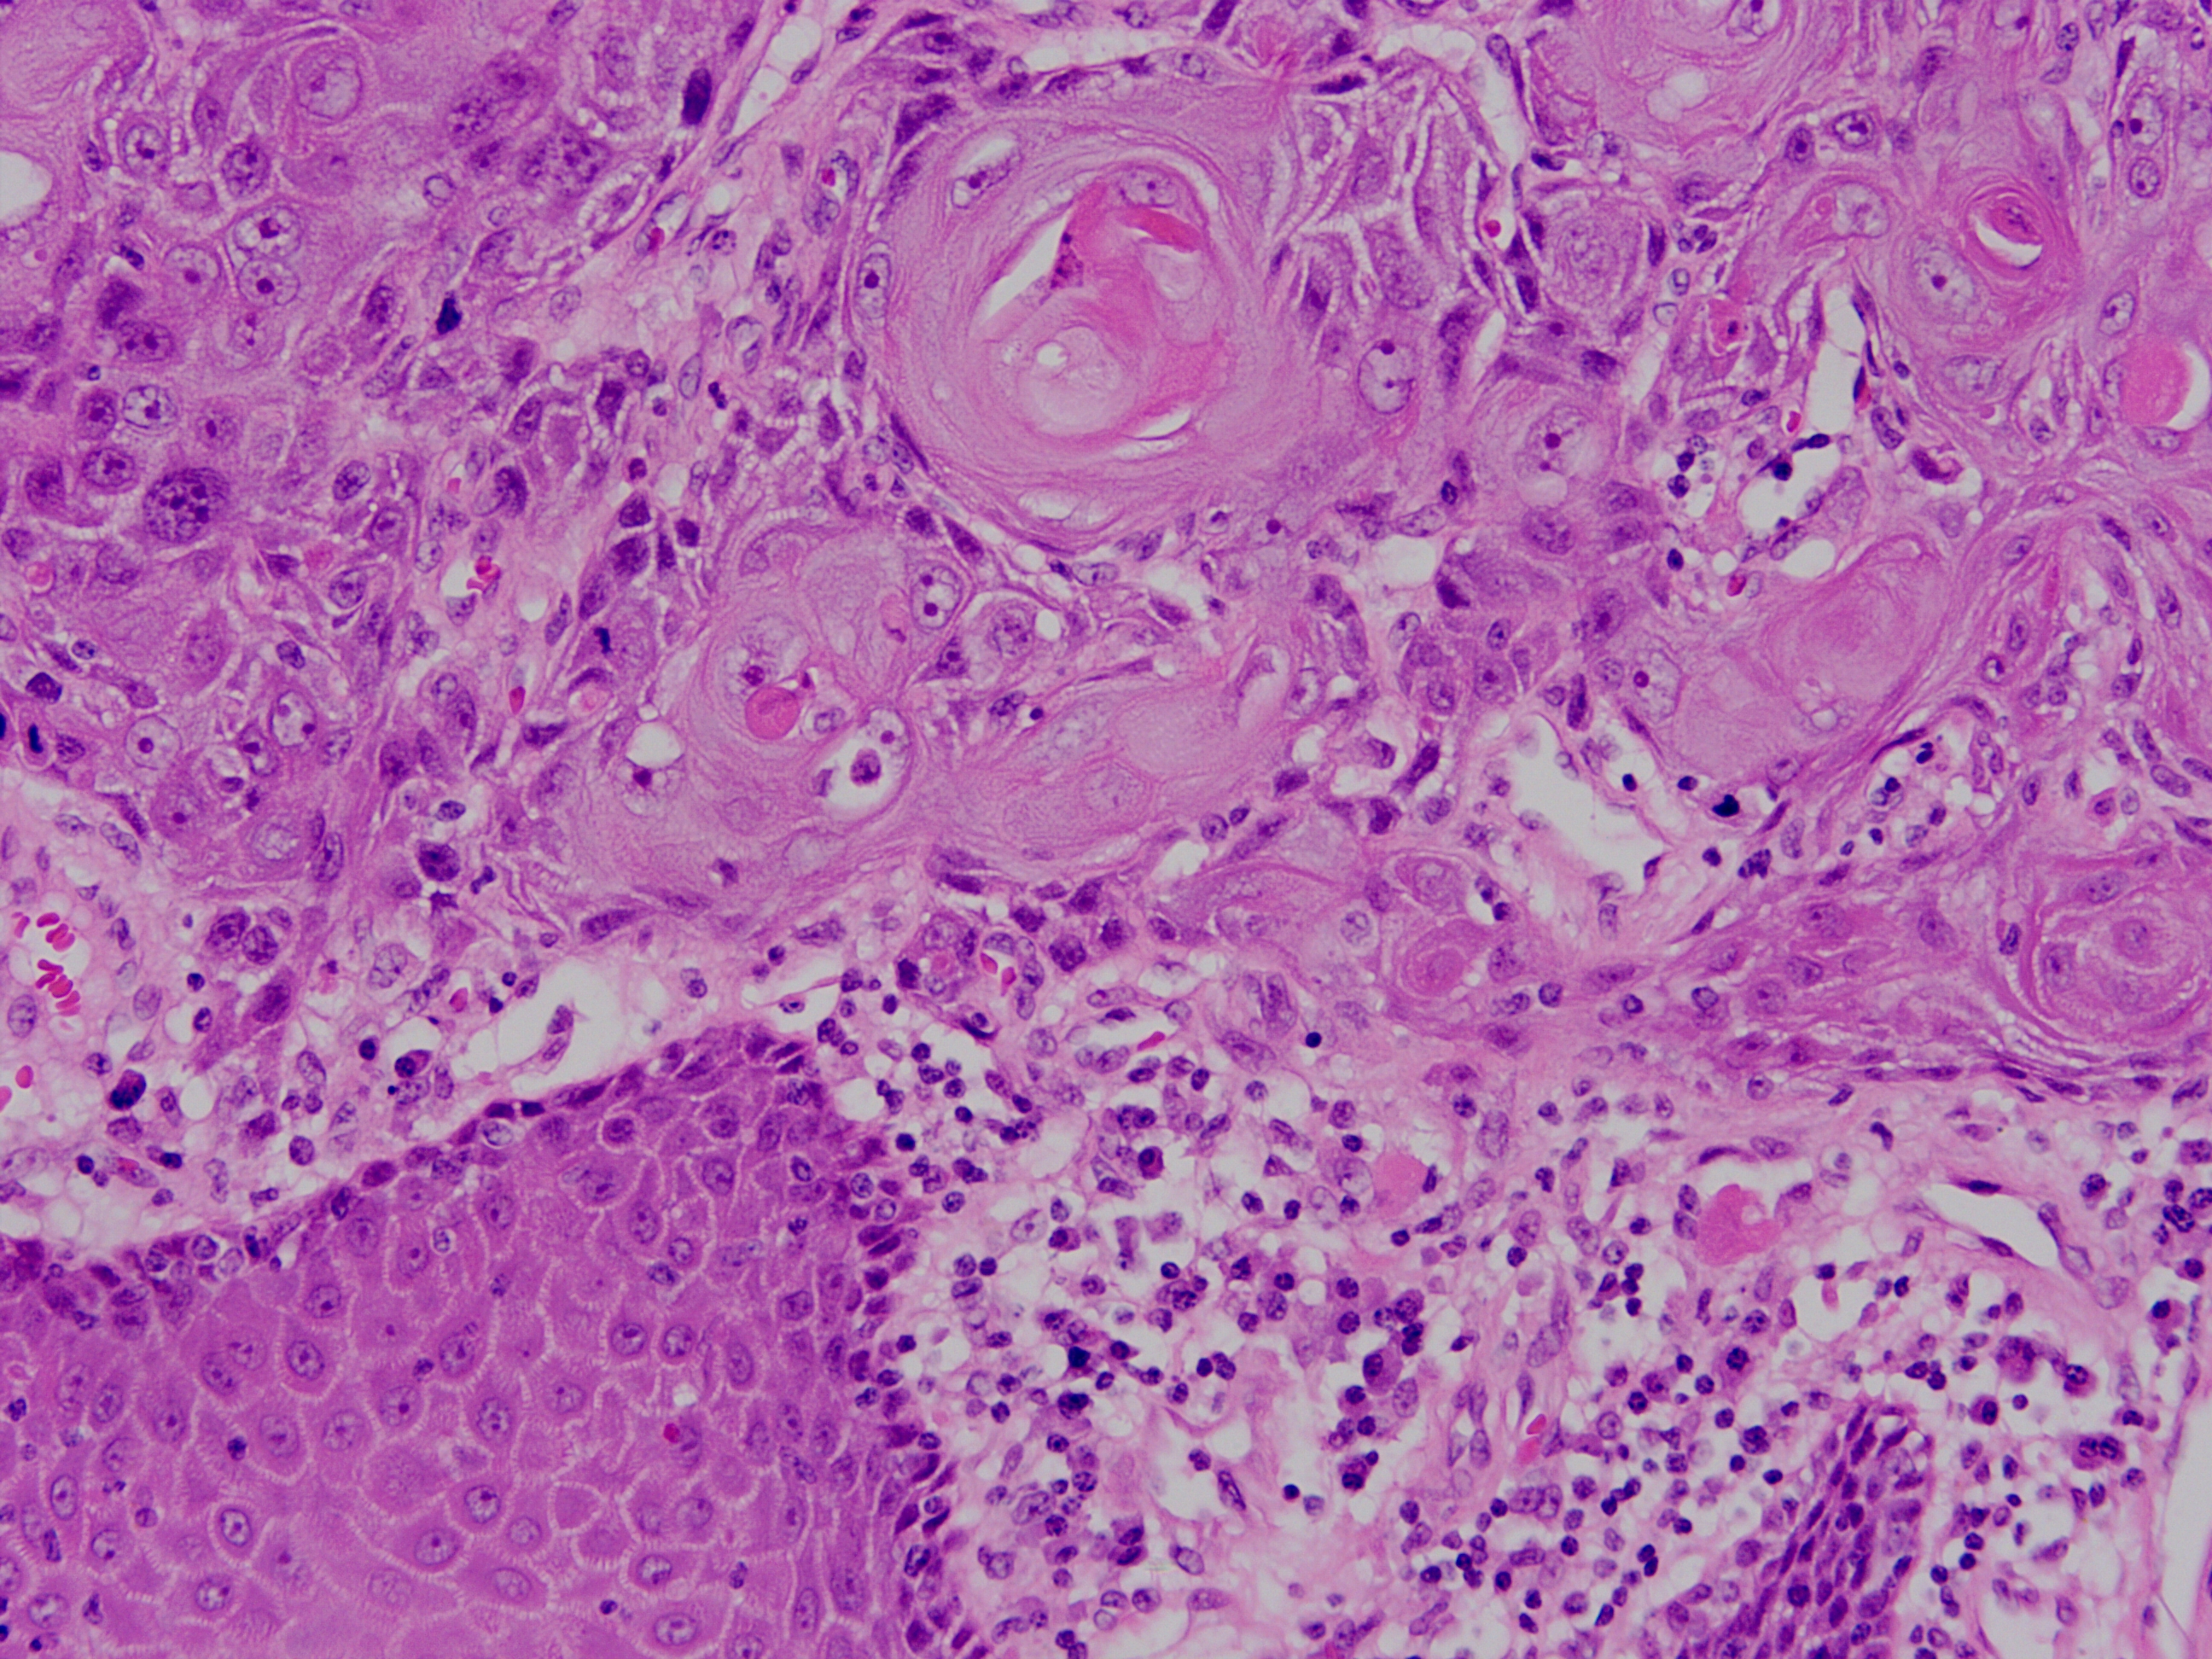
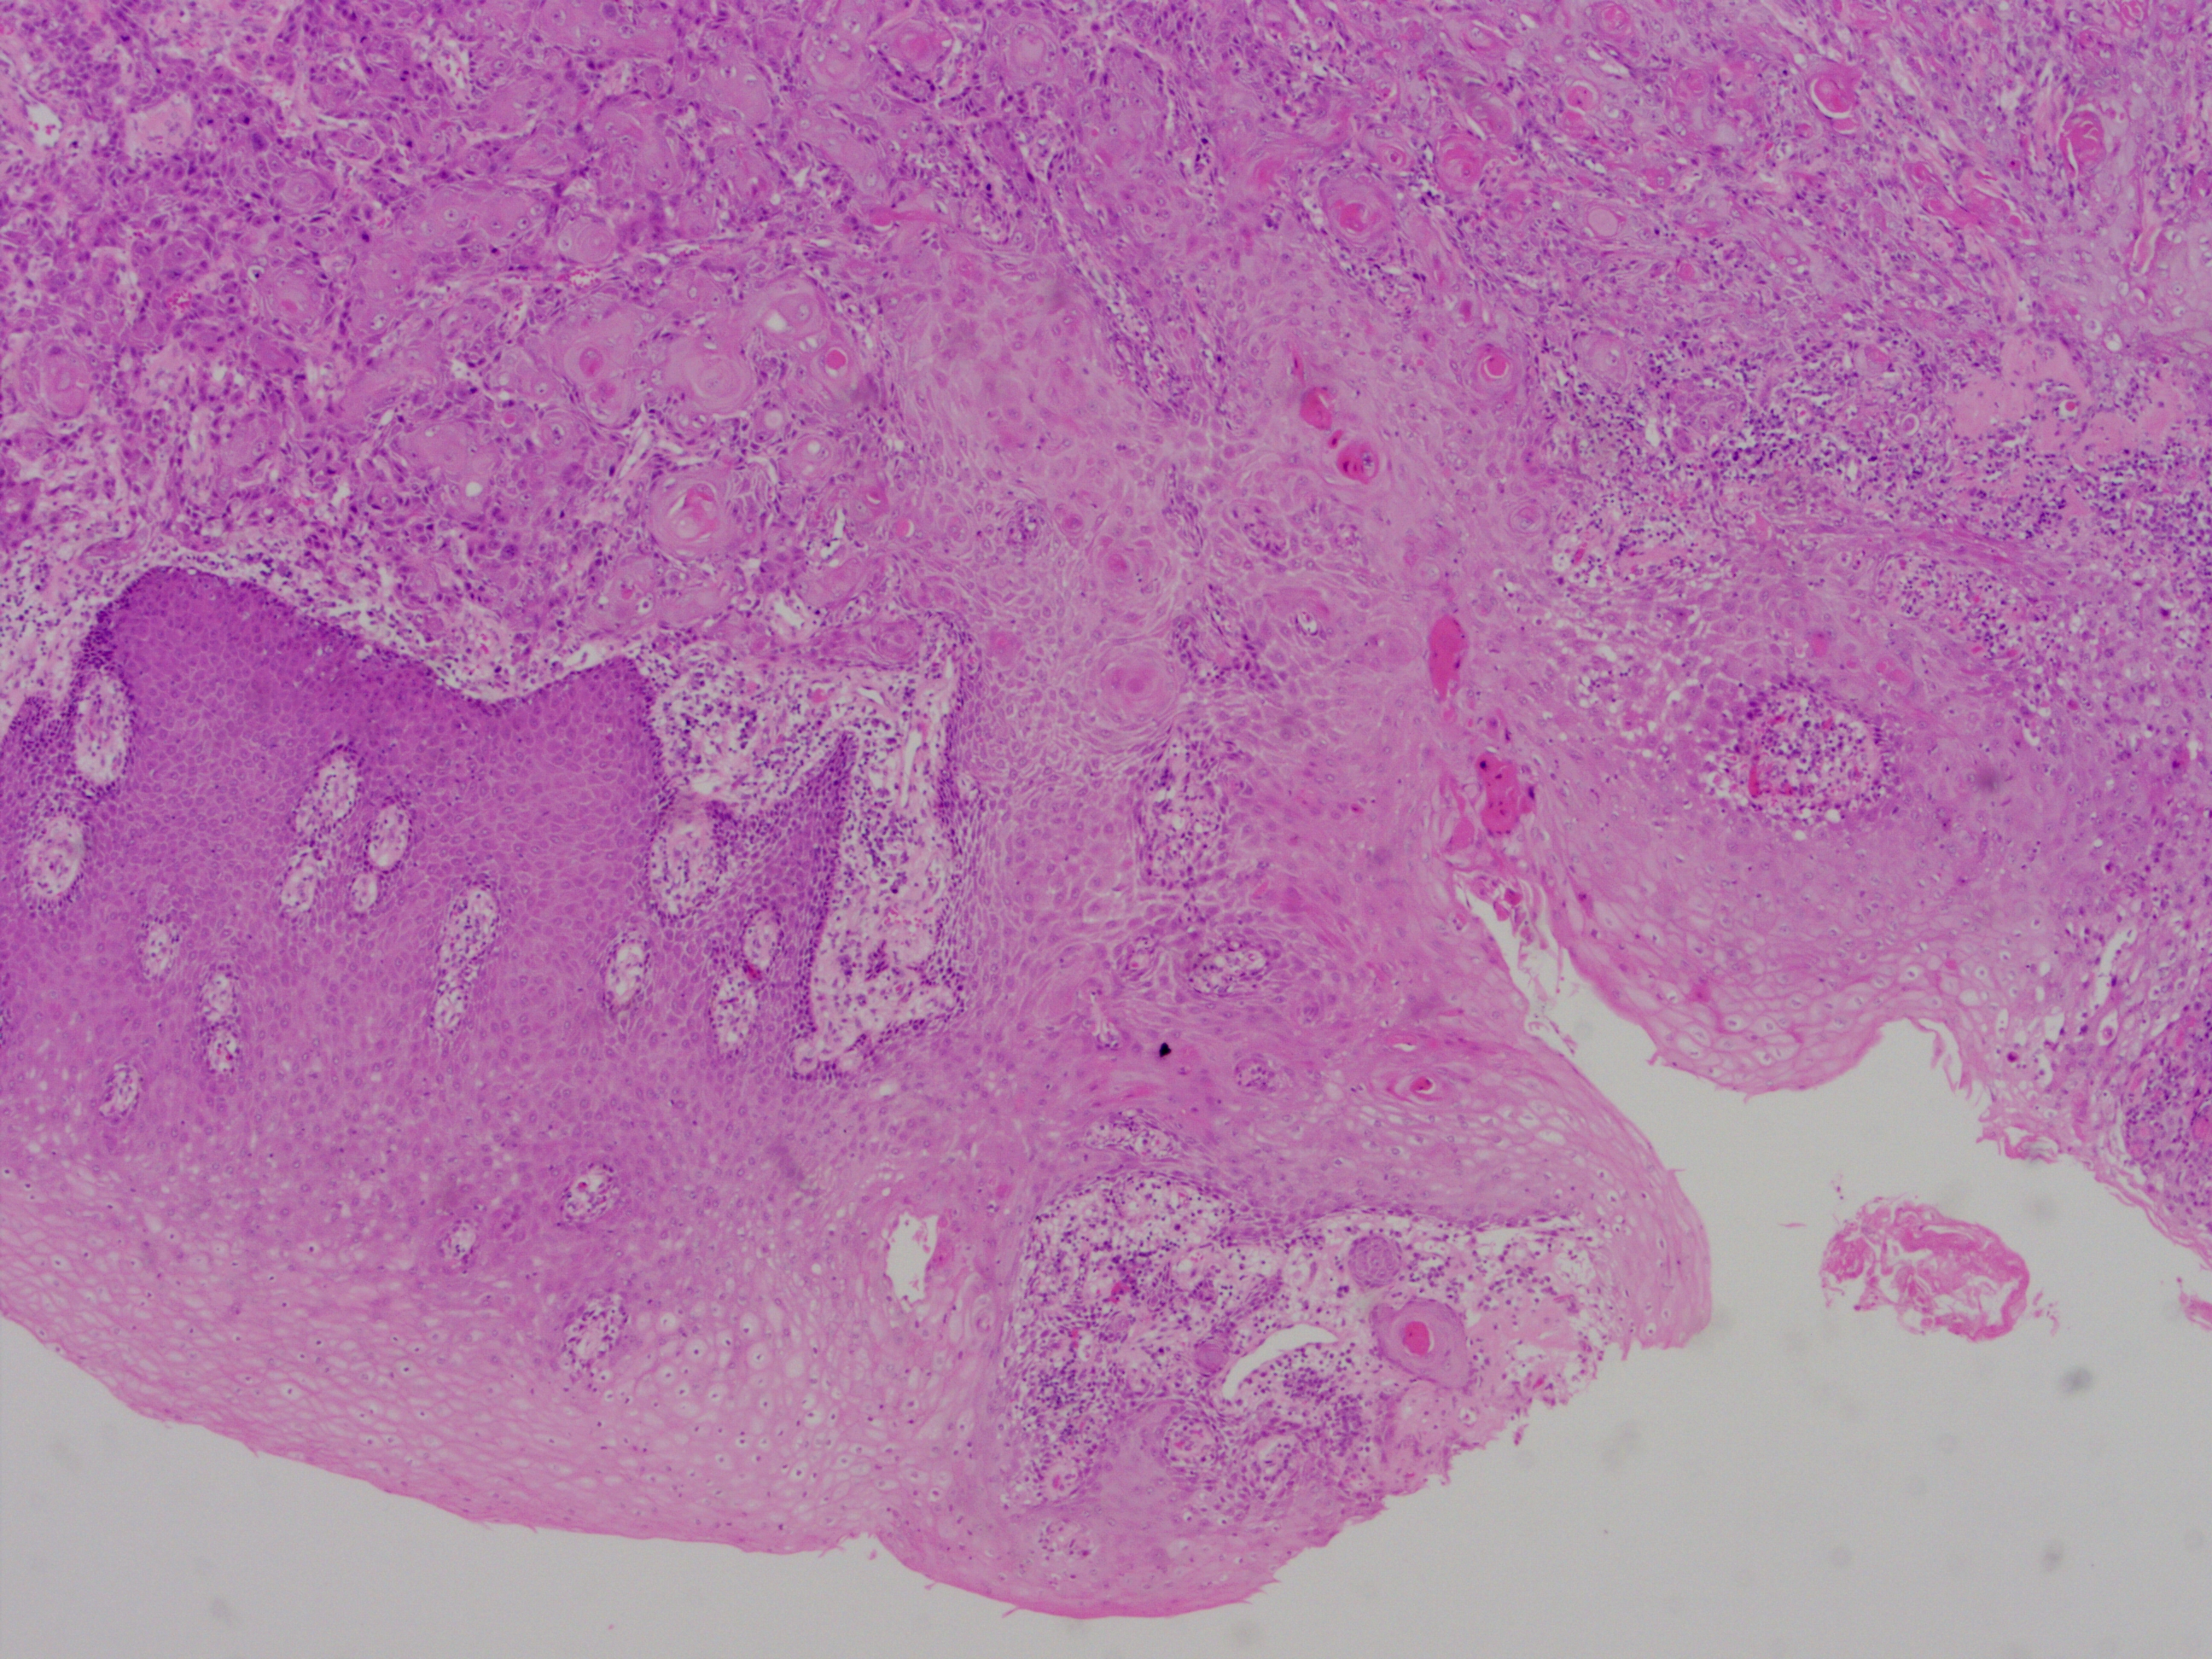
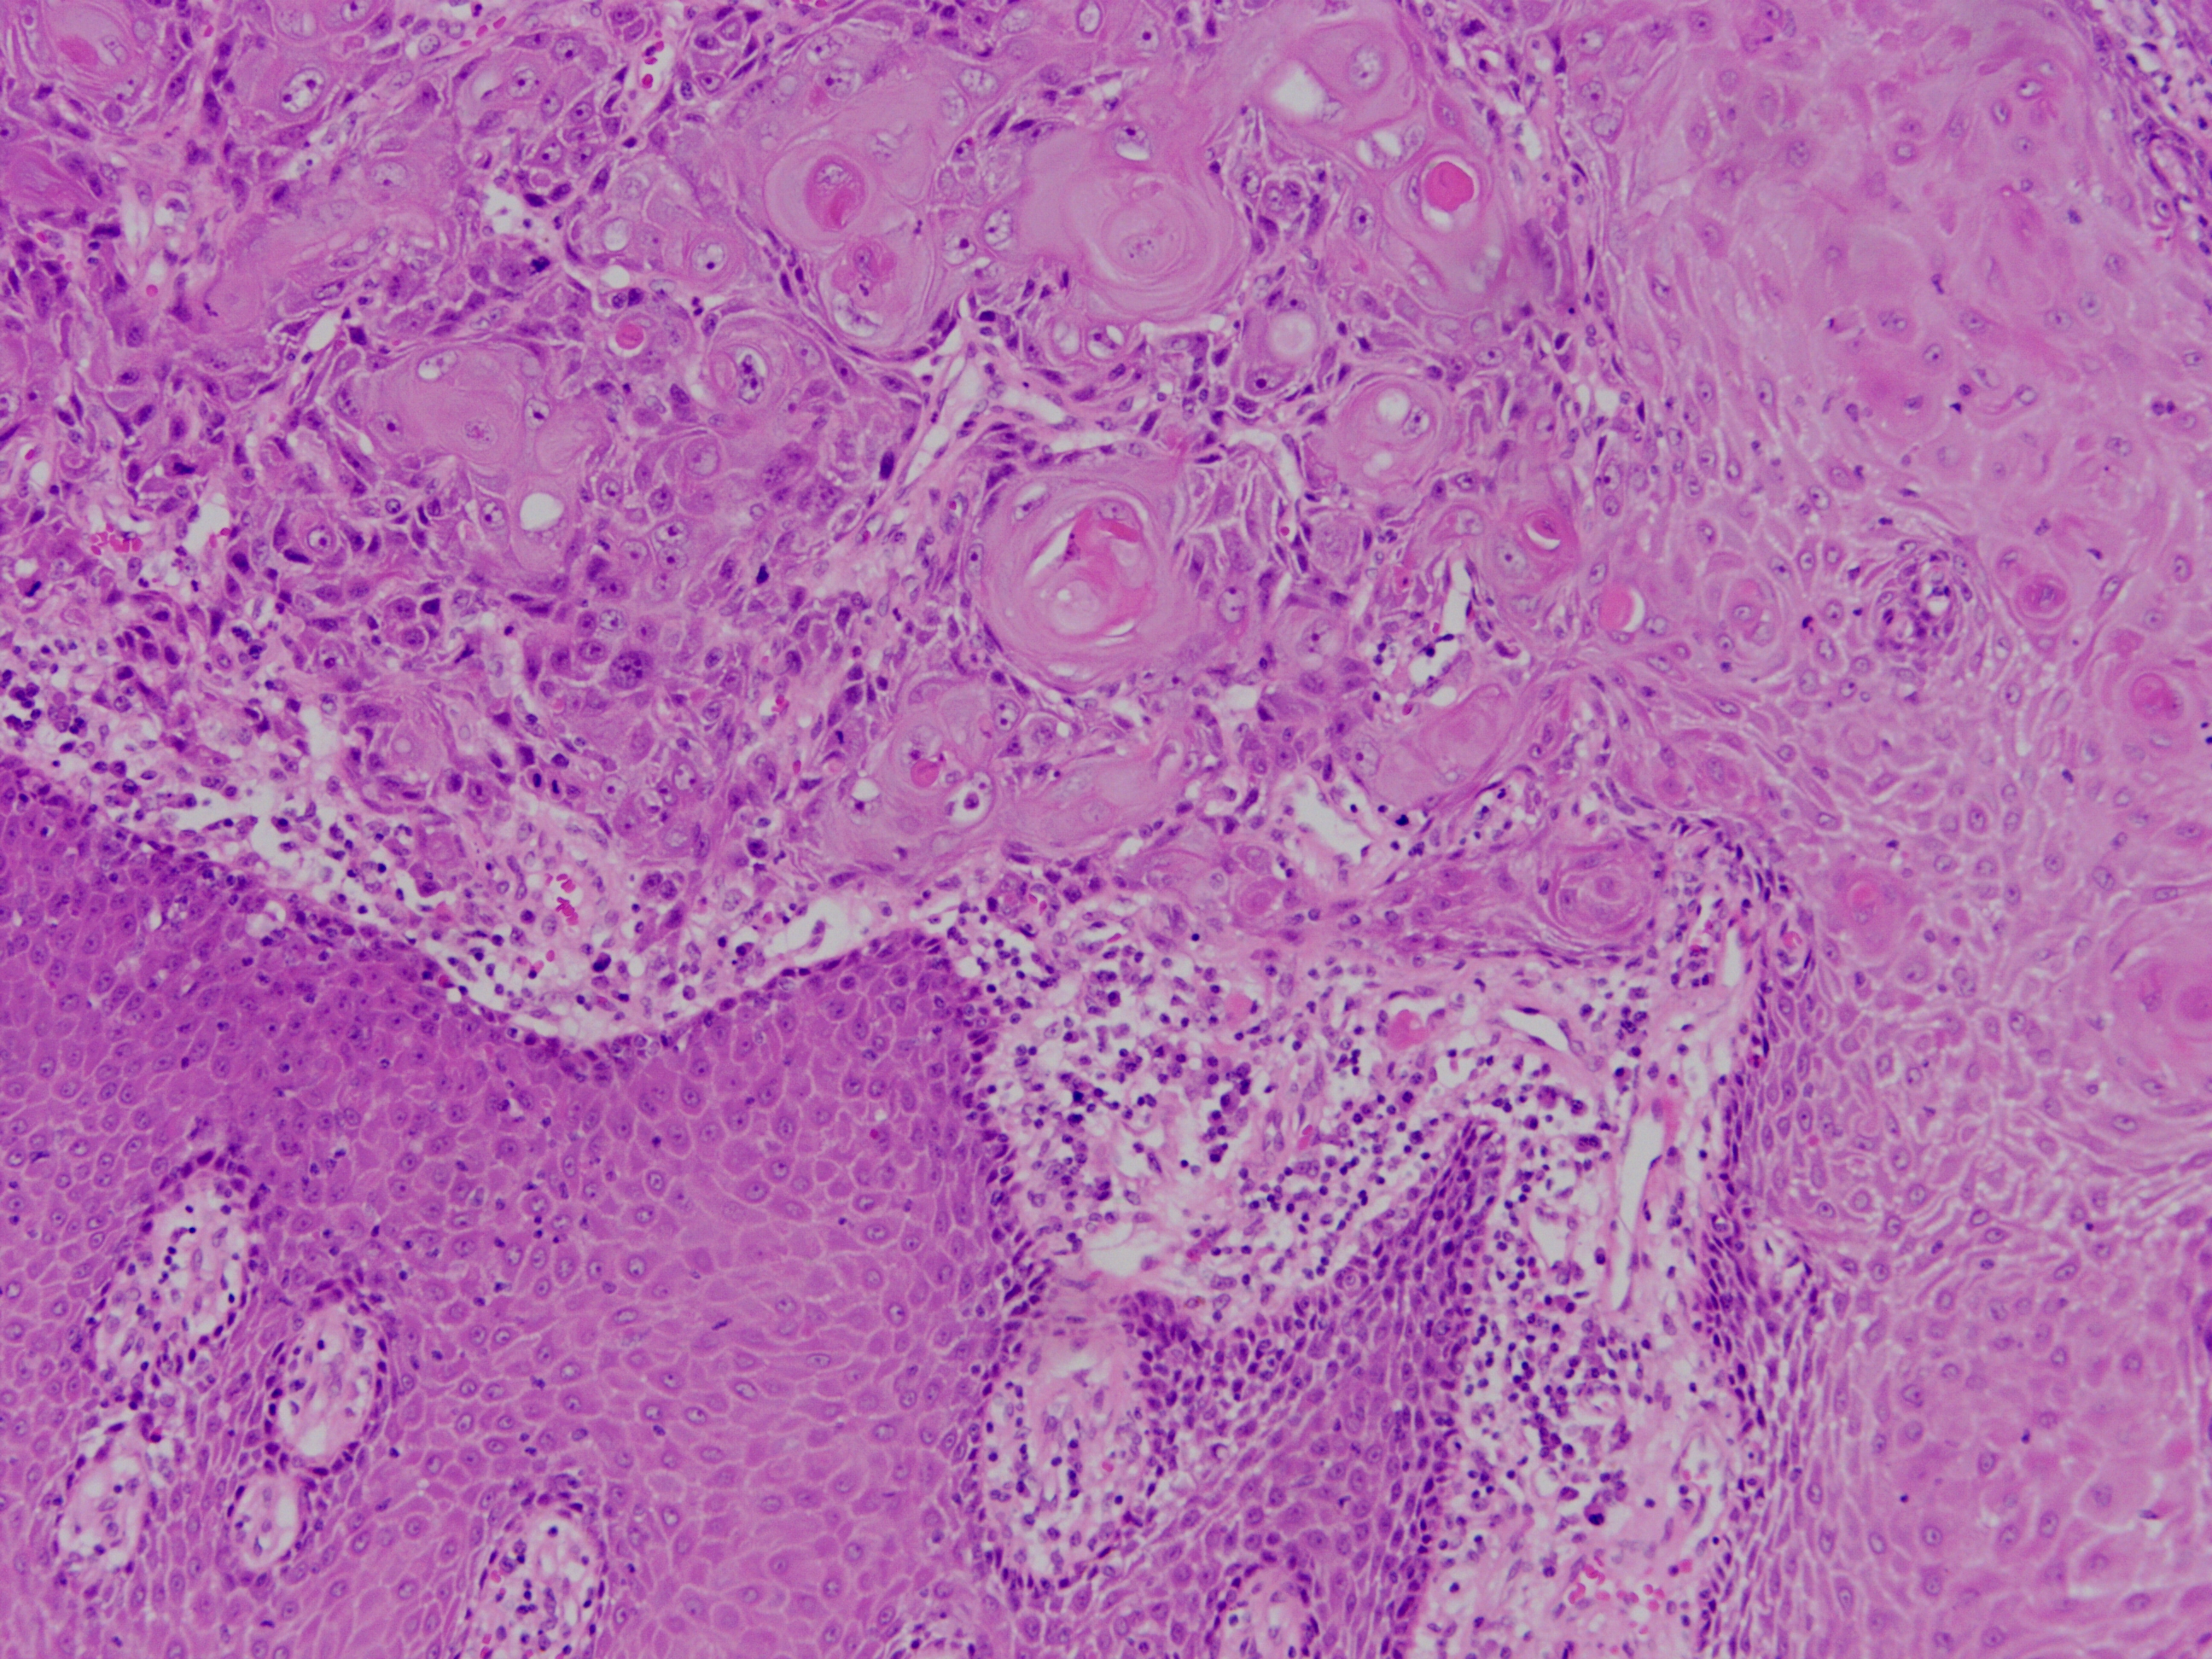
H&E-stained tissue from a patient who had surgery for a lesion of the gingiva or jaw. The photos show the lesion using 20x, 4x and 10x objectives, in that order.
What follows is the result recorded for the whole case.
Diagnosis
Squamous cell carcinoma, well differentiated.